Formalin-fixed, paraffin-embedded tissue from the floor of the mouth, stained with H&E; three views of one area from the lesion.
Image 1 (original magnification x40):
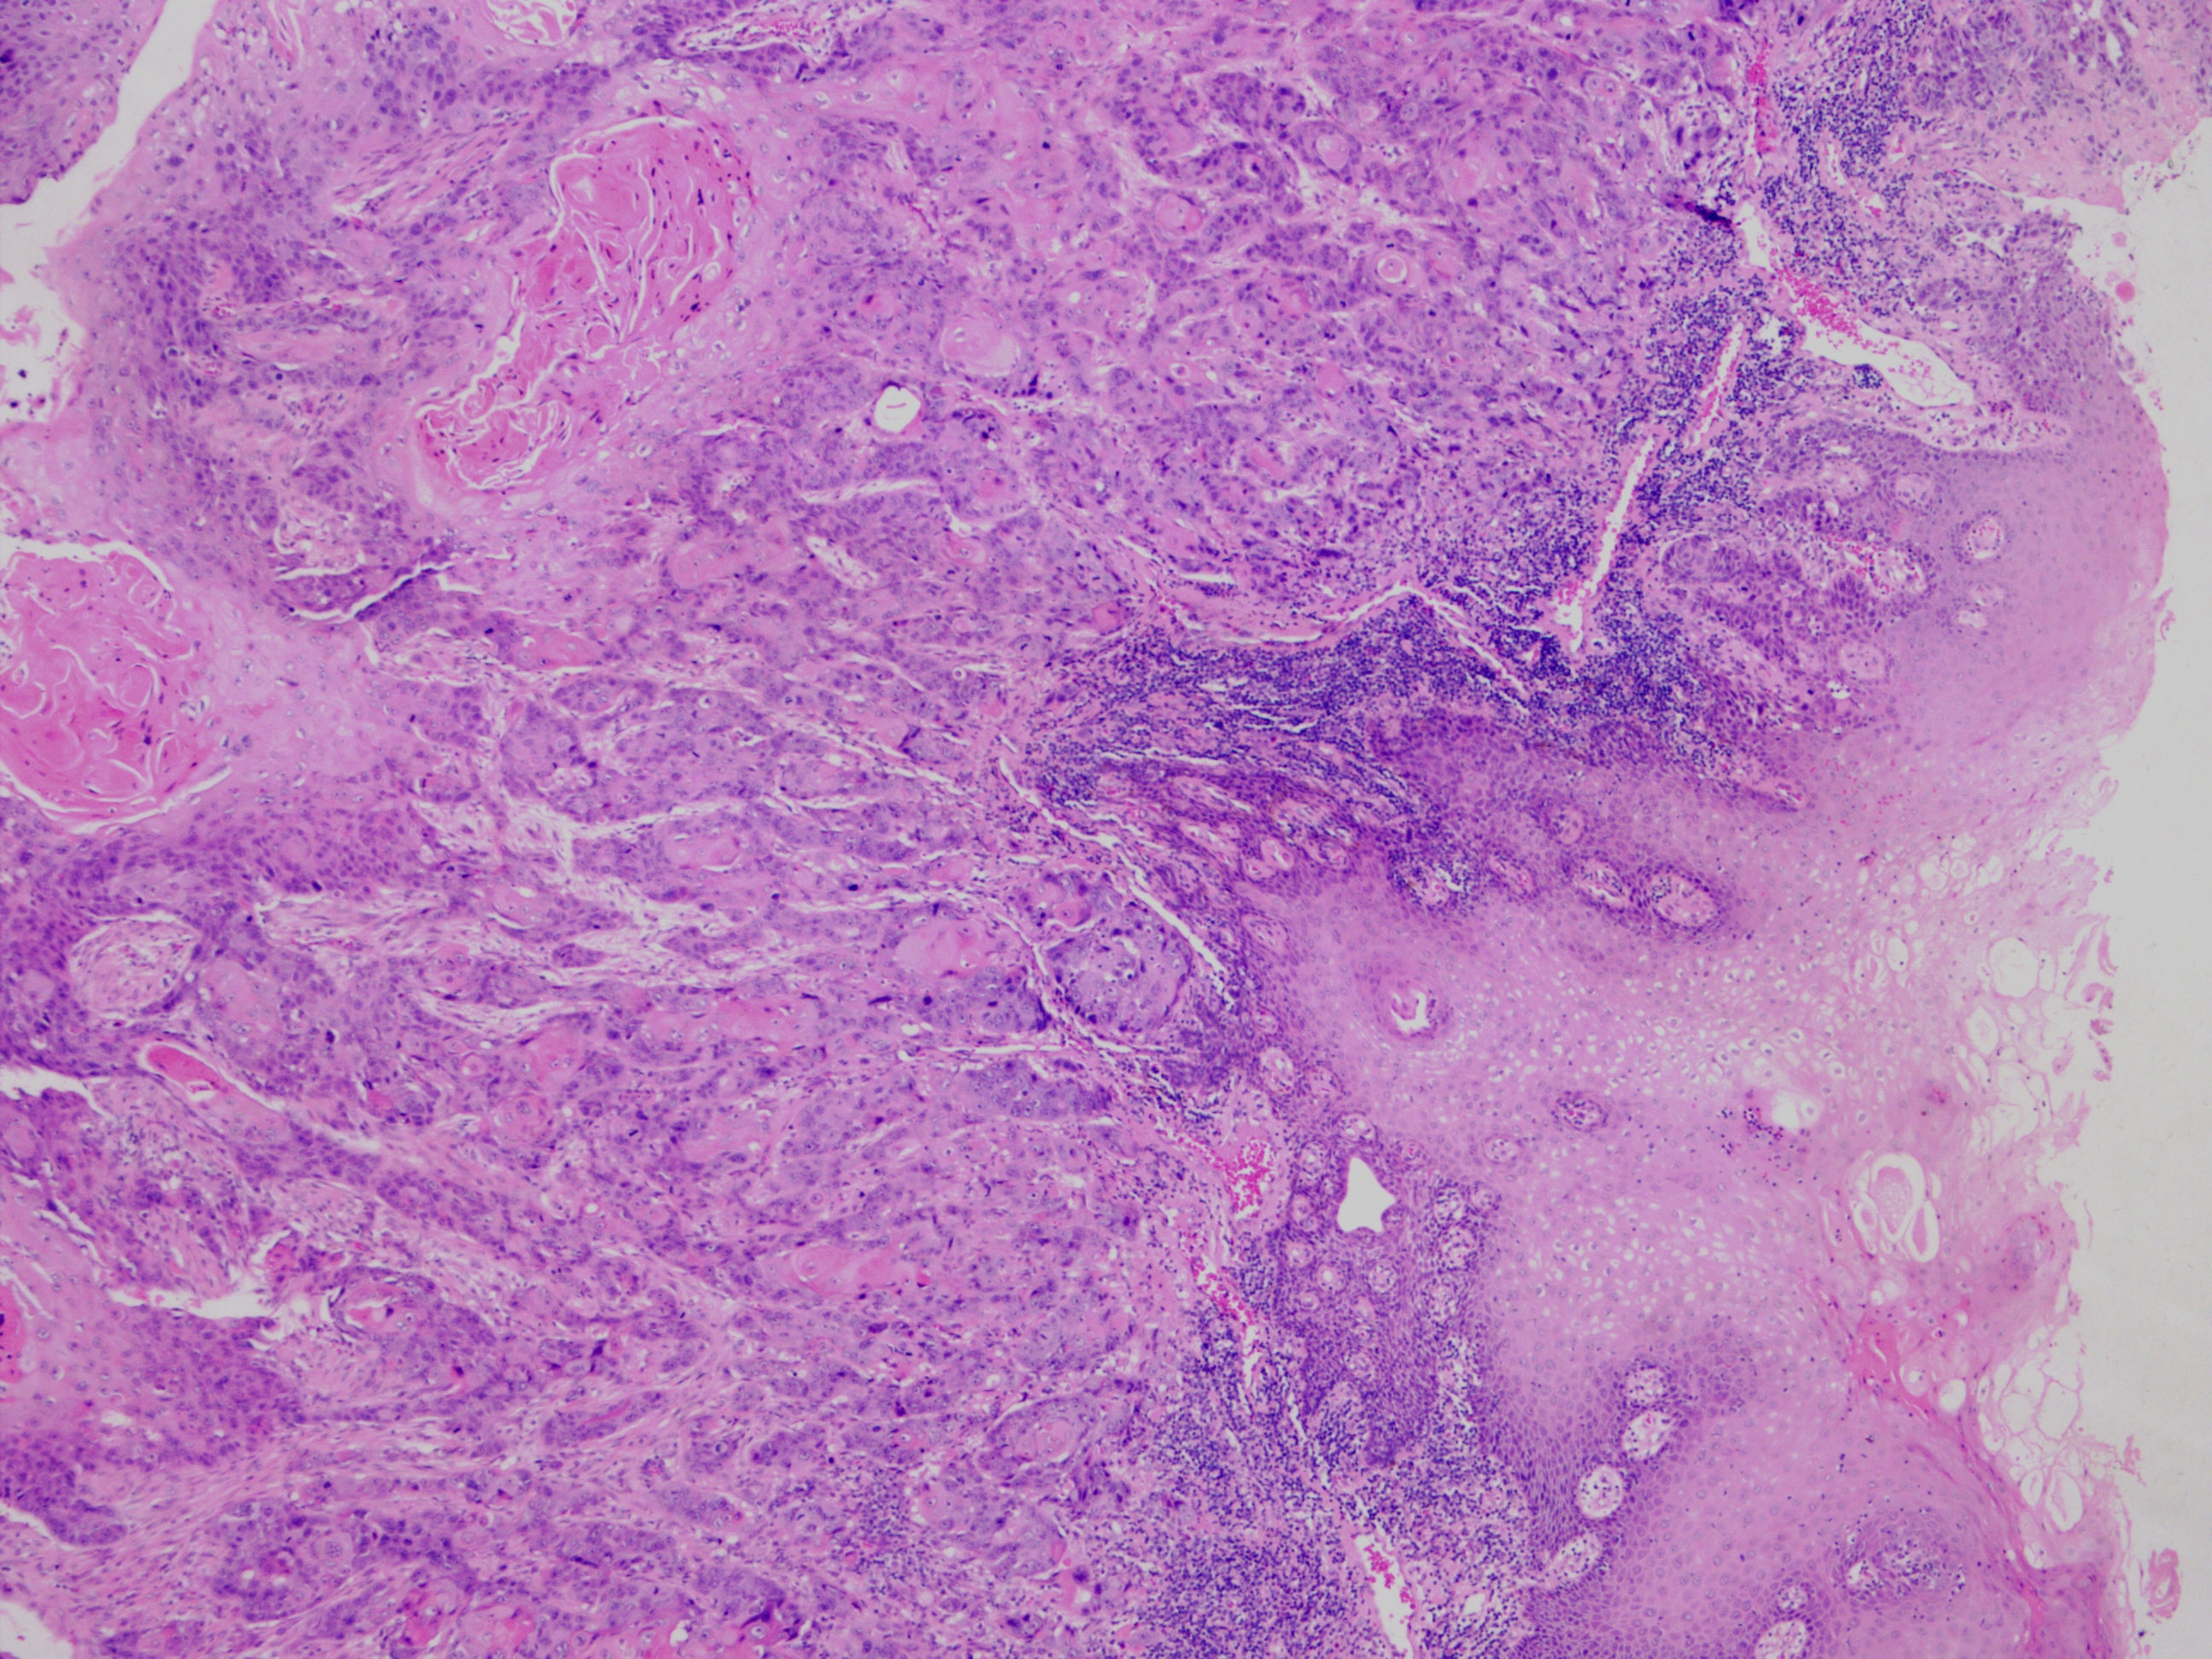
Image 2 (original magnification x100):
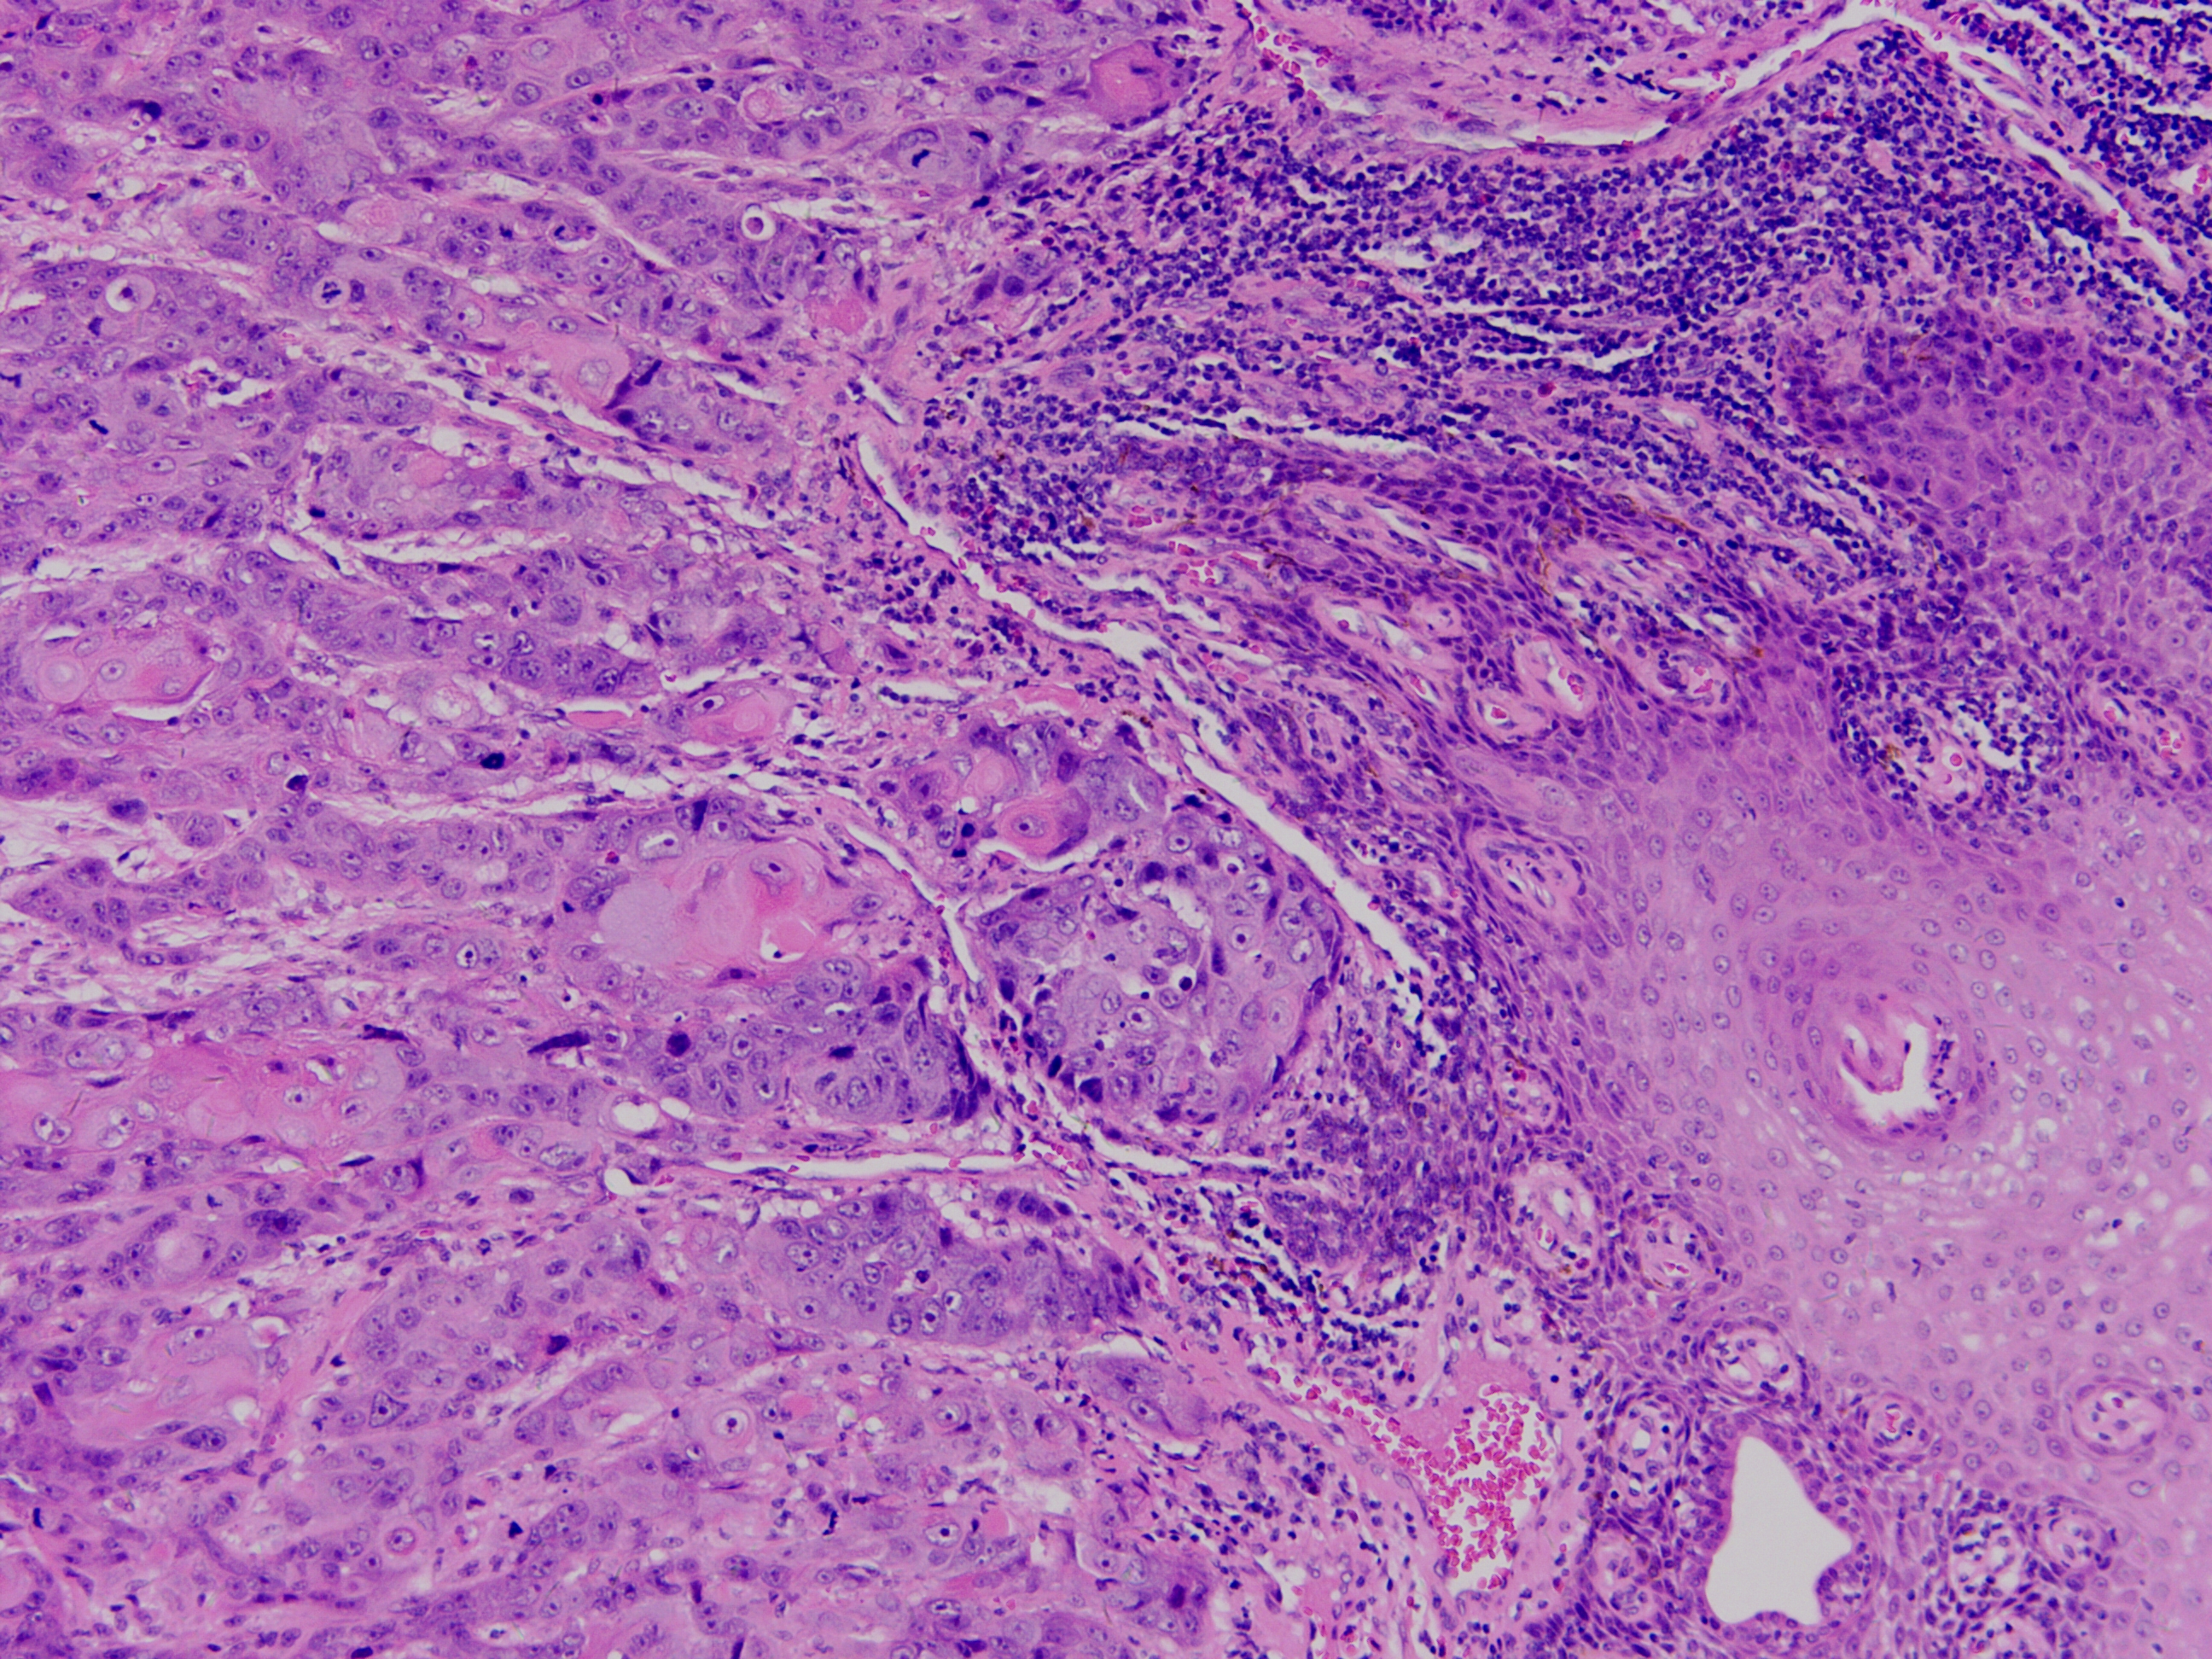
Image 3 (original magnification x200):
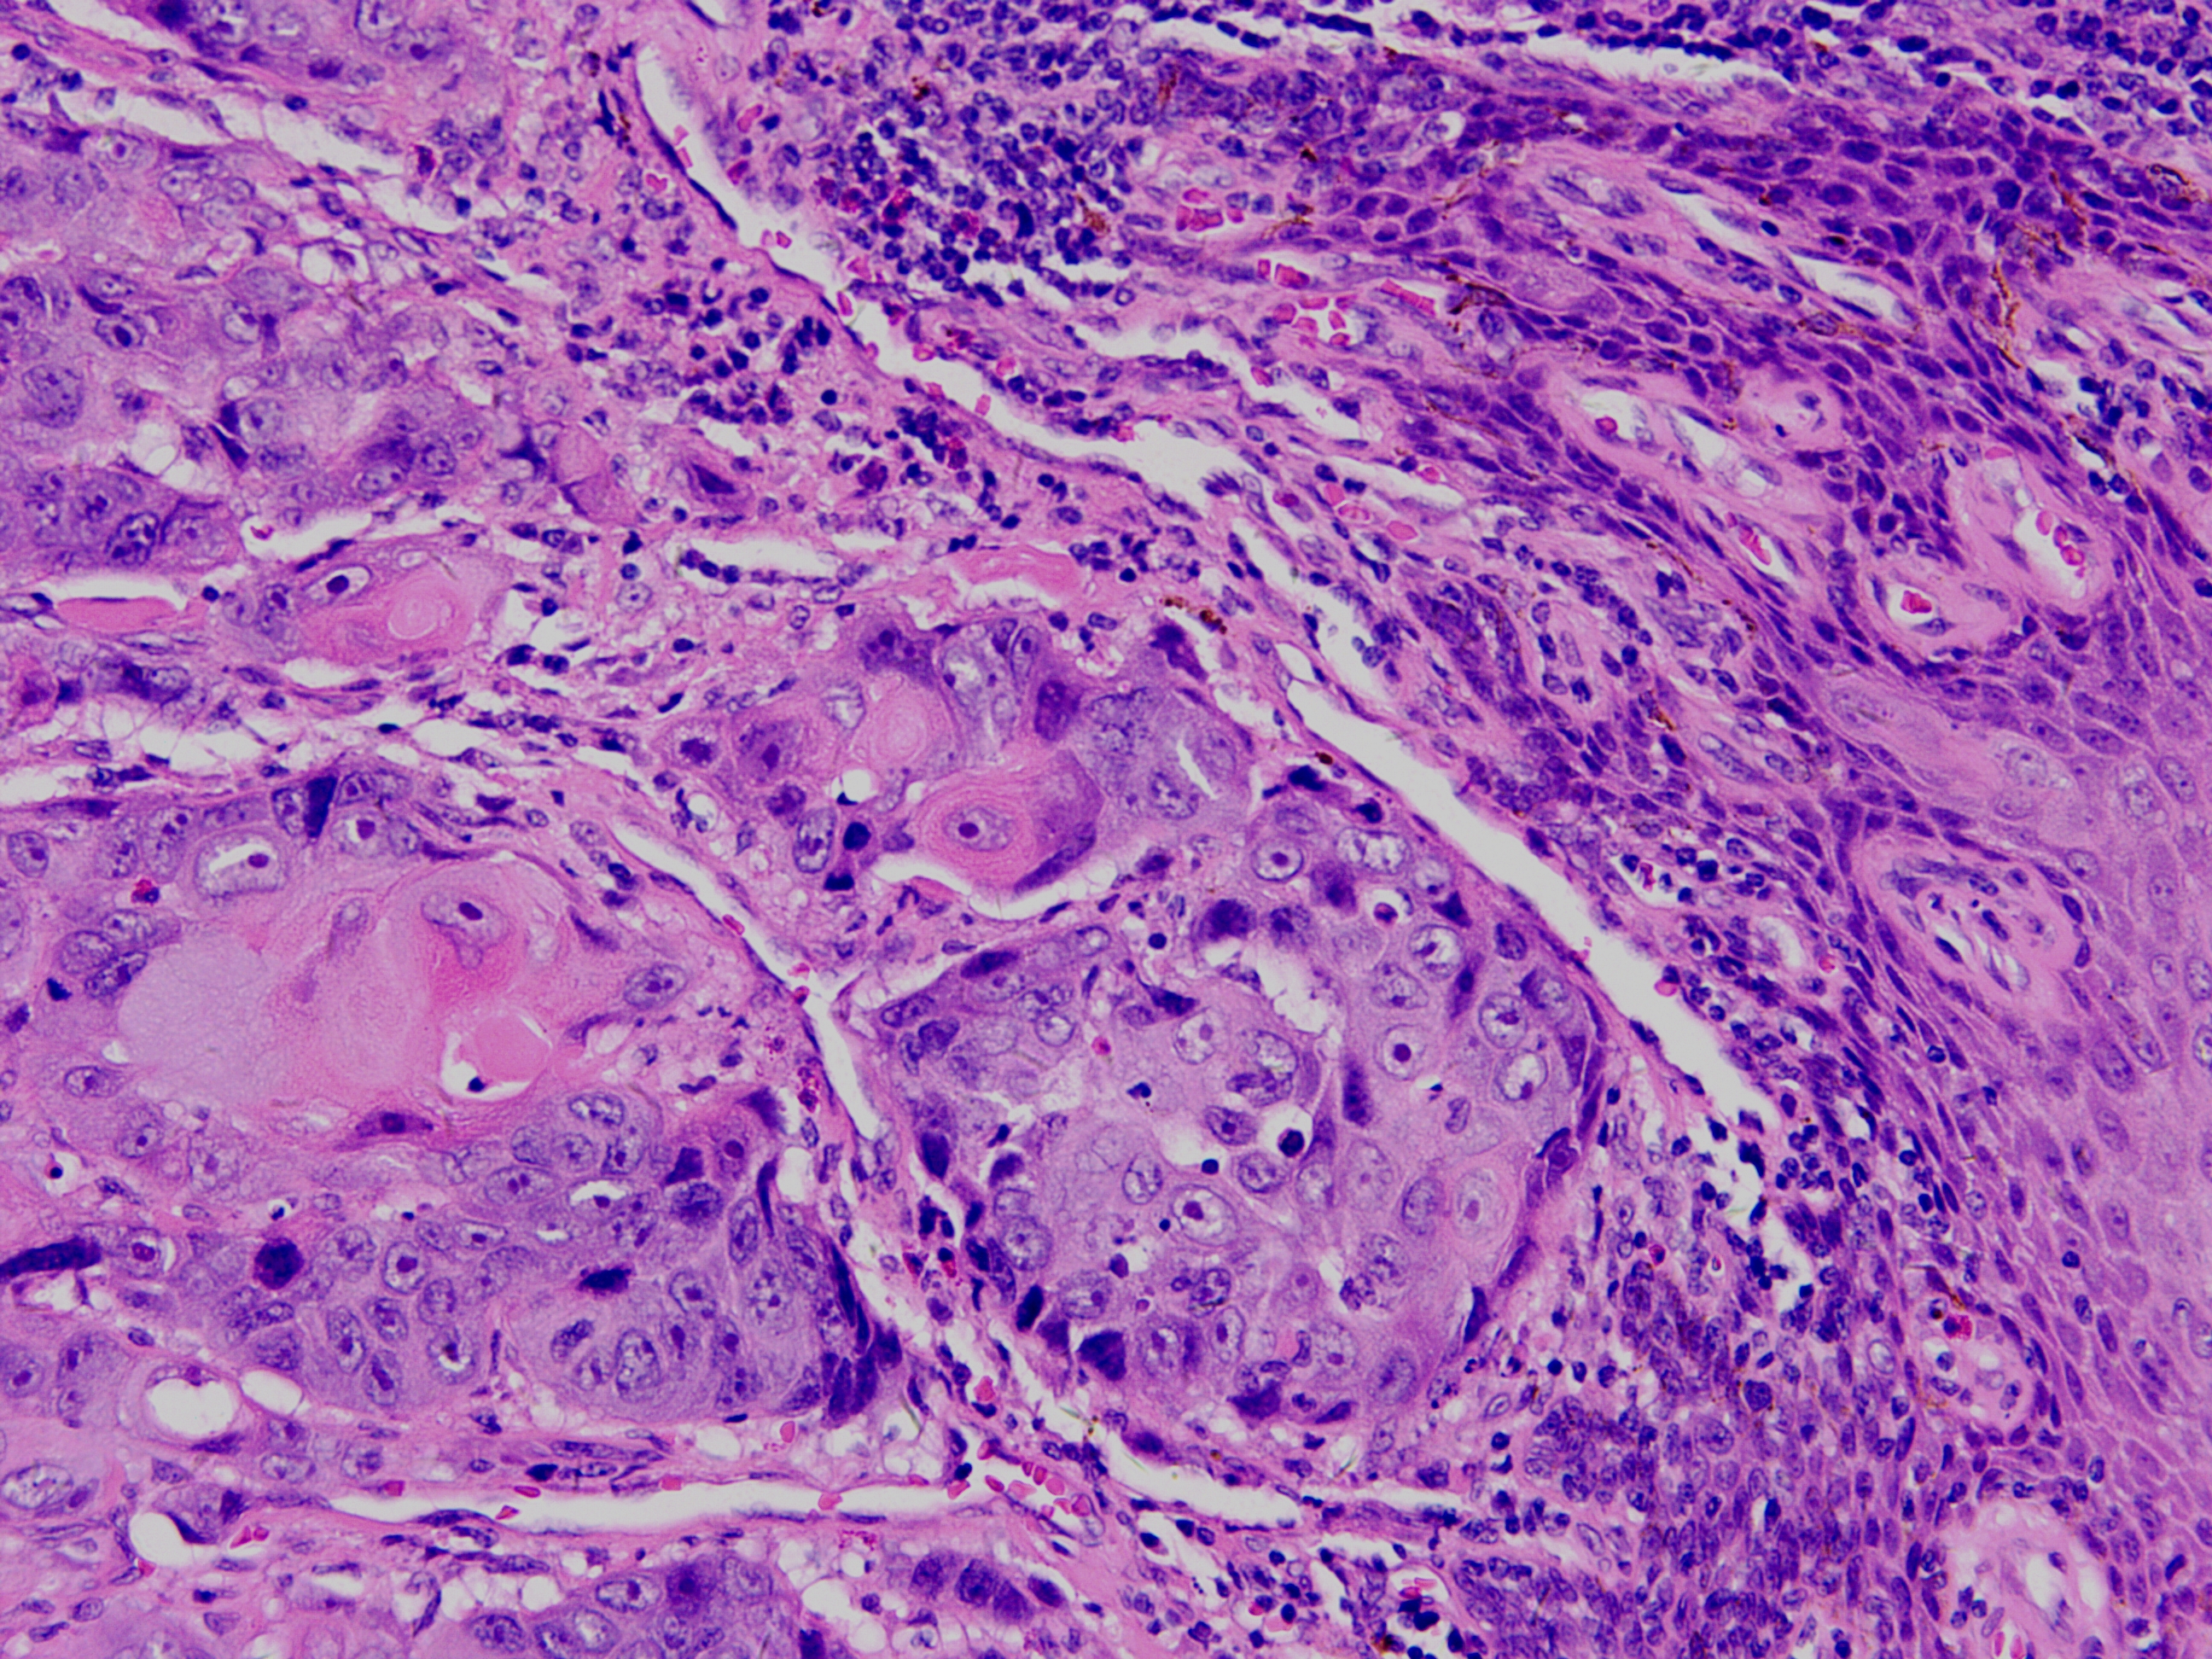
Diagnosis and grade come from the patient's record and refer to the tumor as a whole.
The tumor was diagnosed as squamous cell carcinoma, moderately differentiated.